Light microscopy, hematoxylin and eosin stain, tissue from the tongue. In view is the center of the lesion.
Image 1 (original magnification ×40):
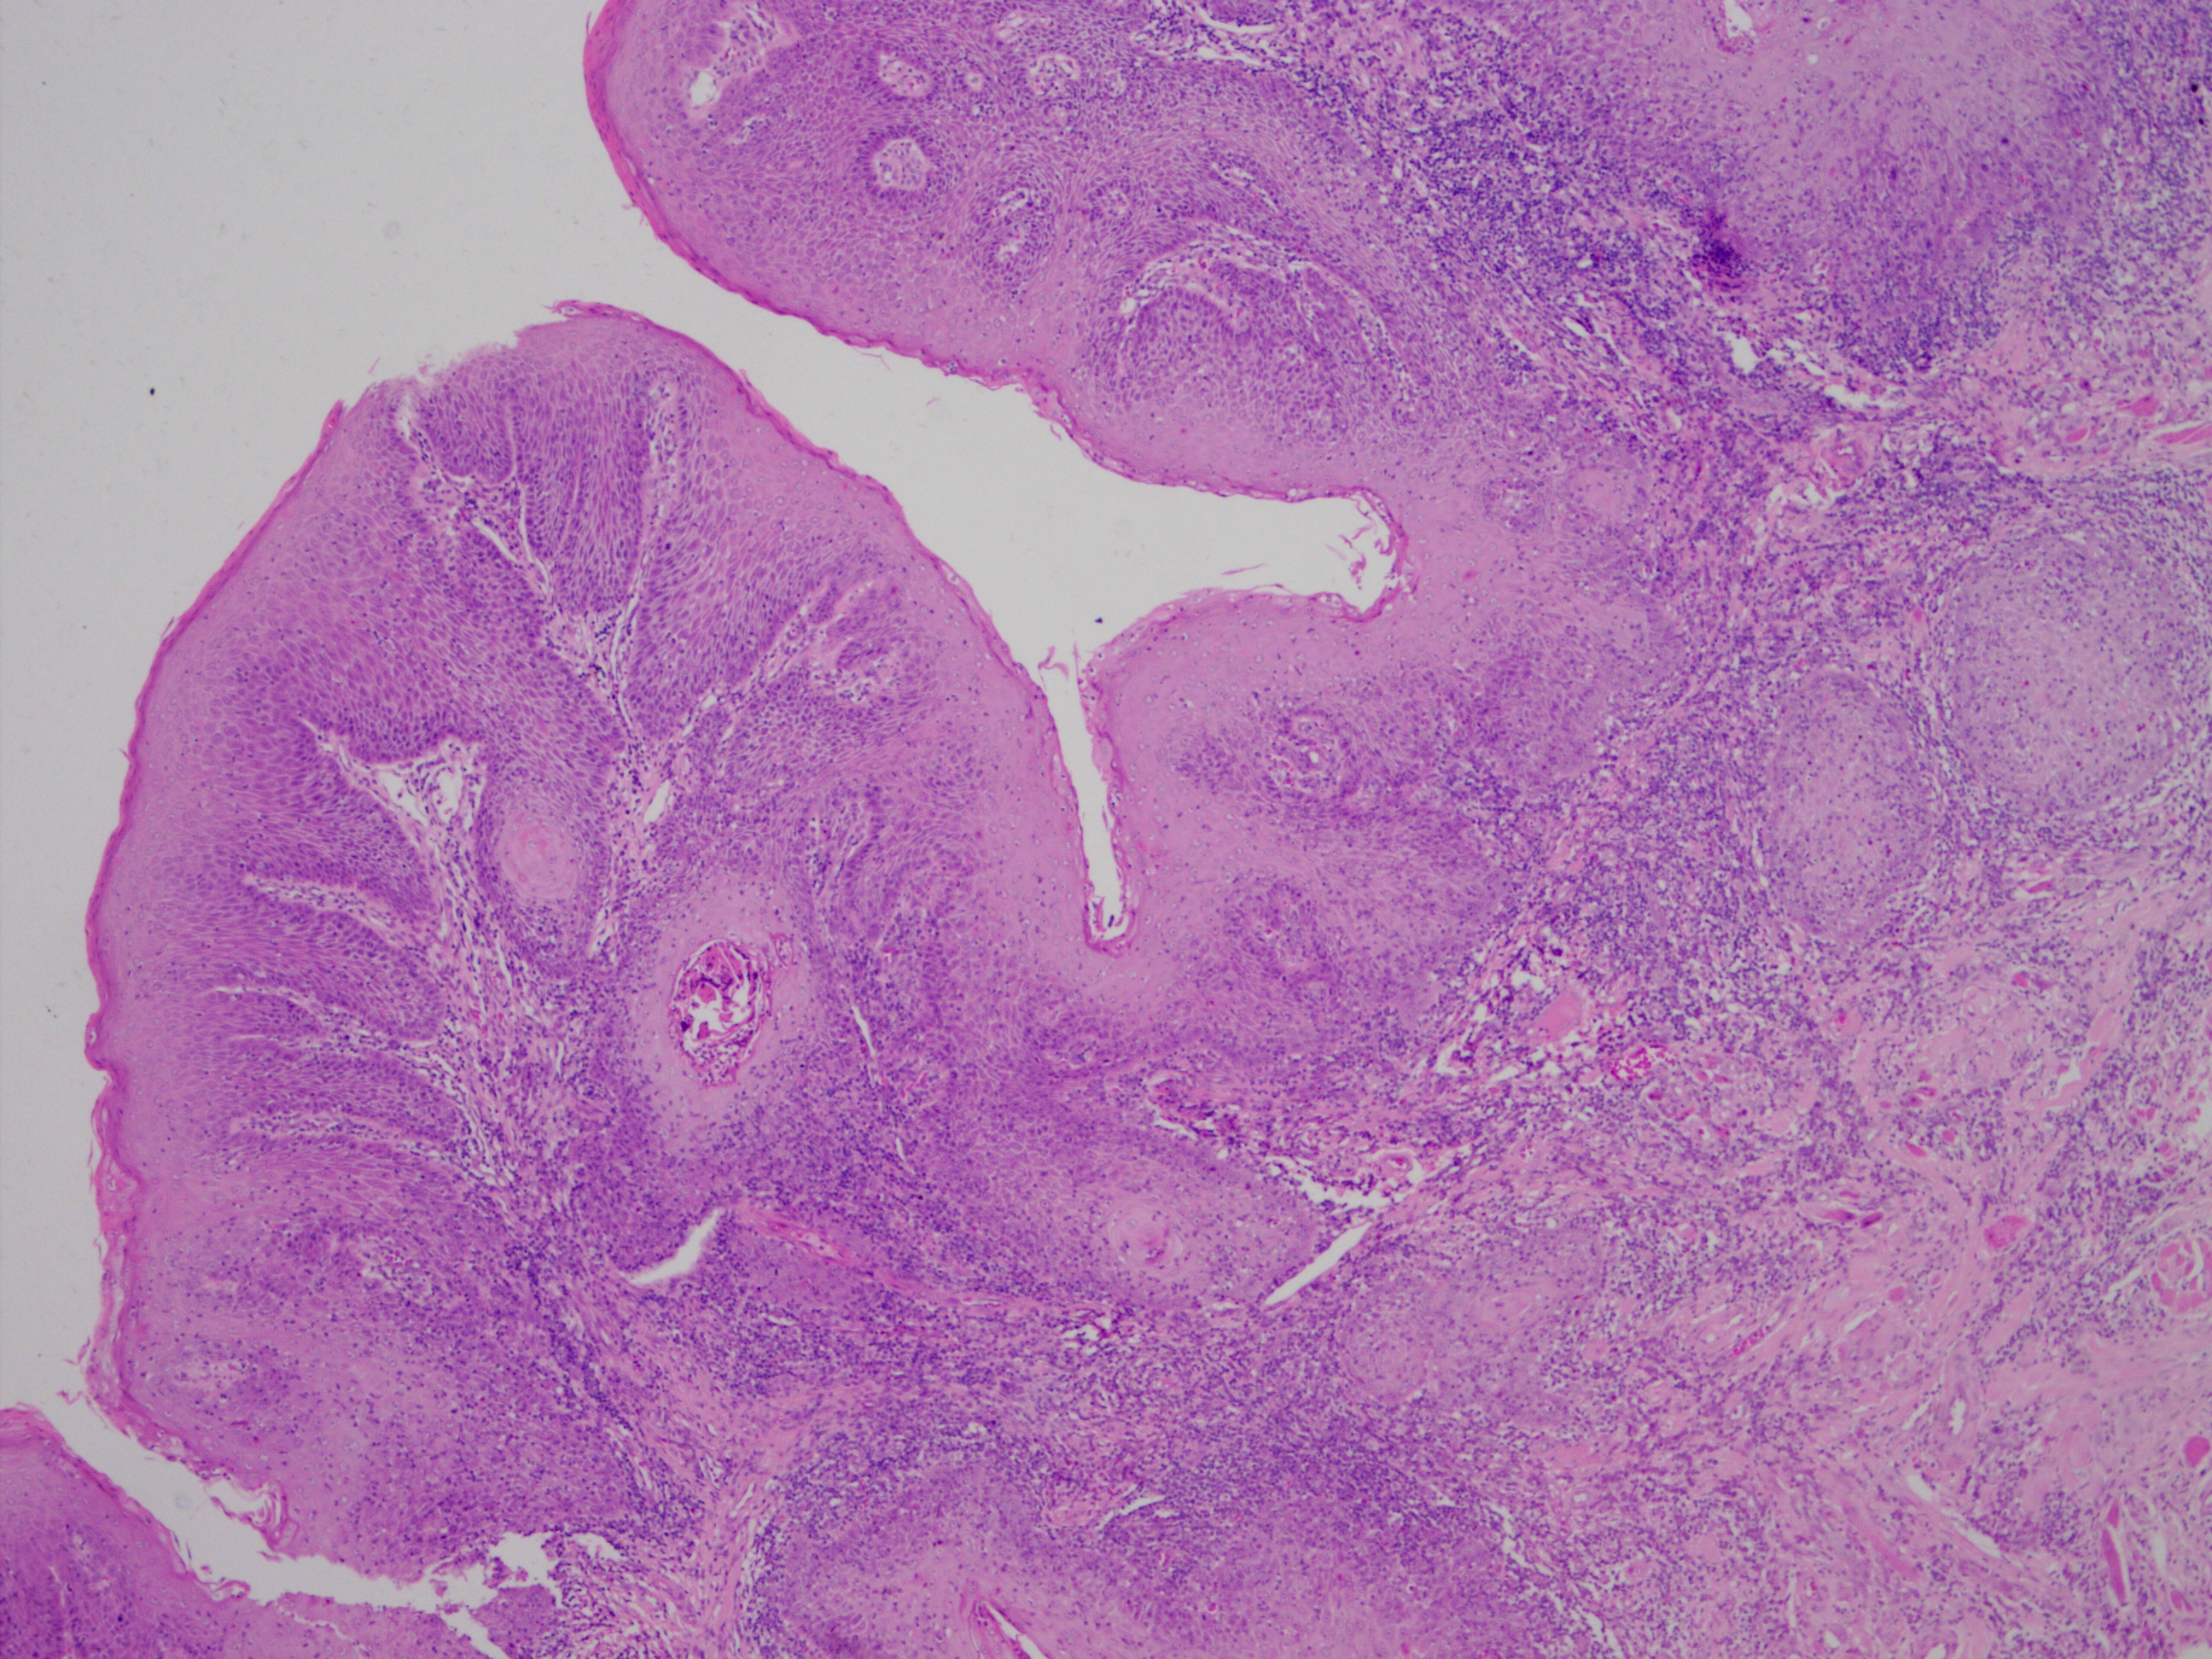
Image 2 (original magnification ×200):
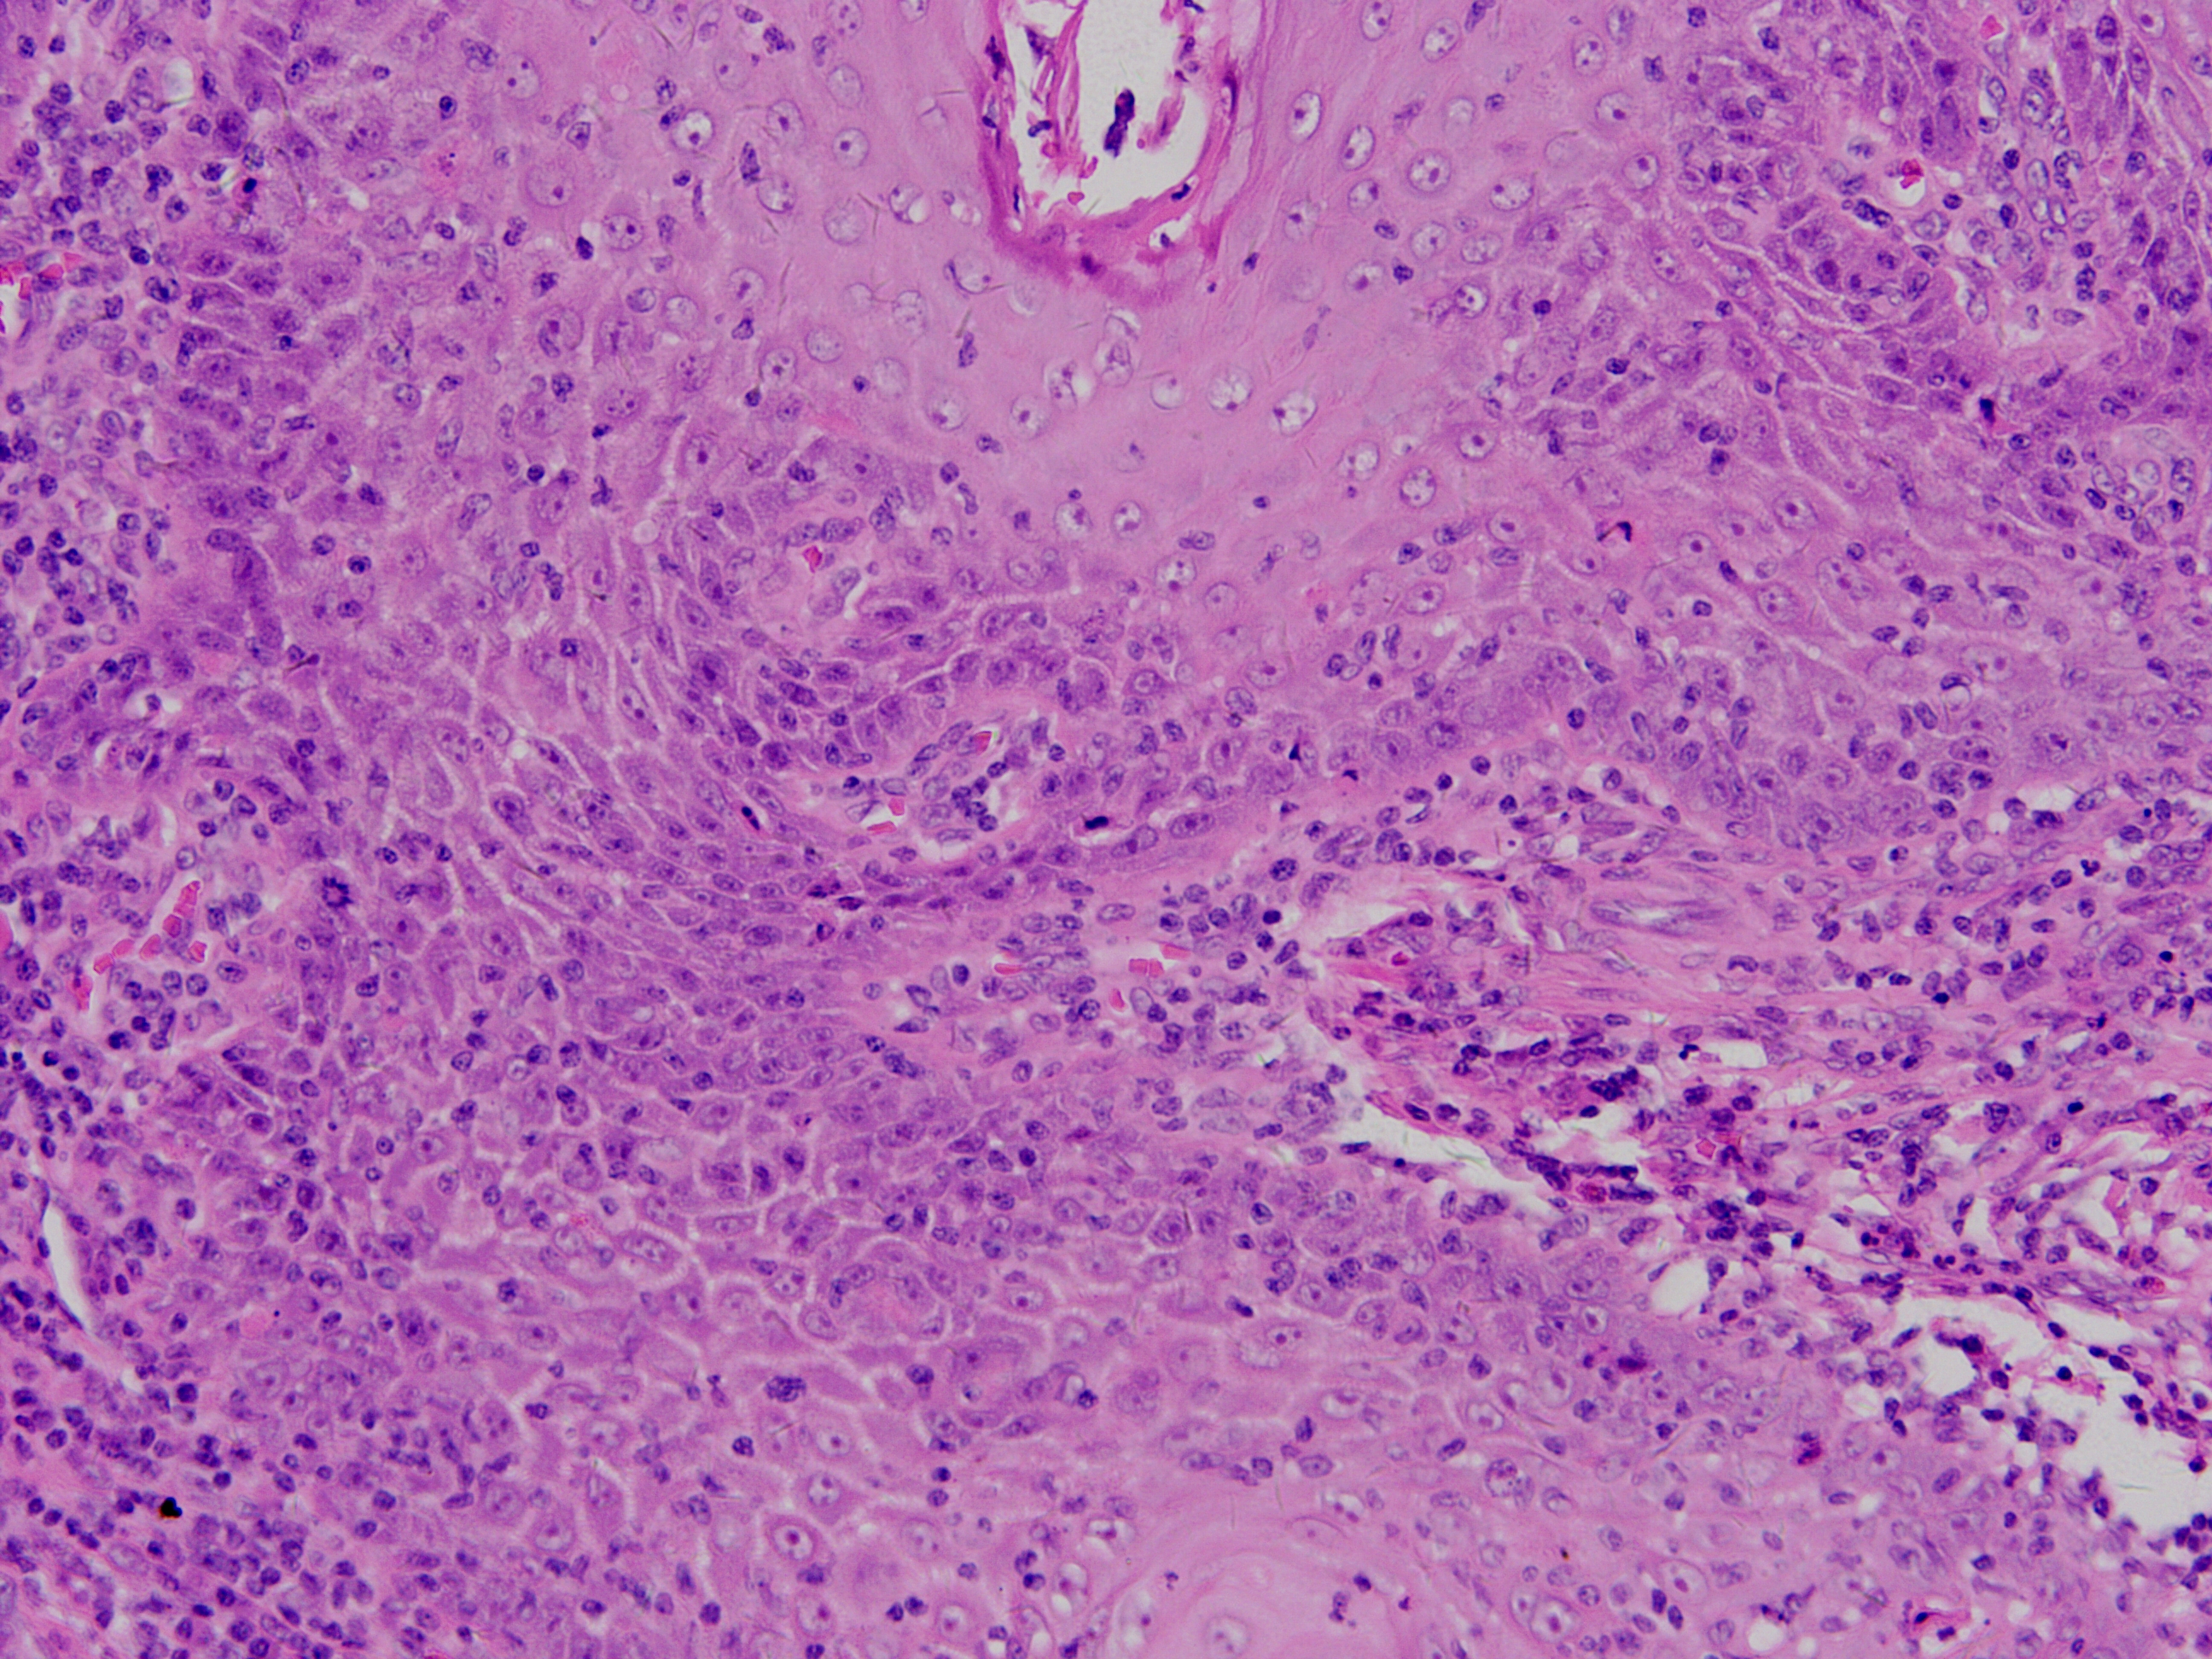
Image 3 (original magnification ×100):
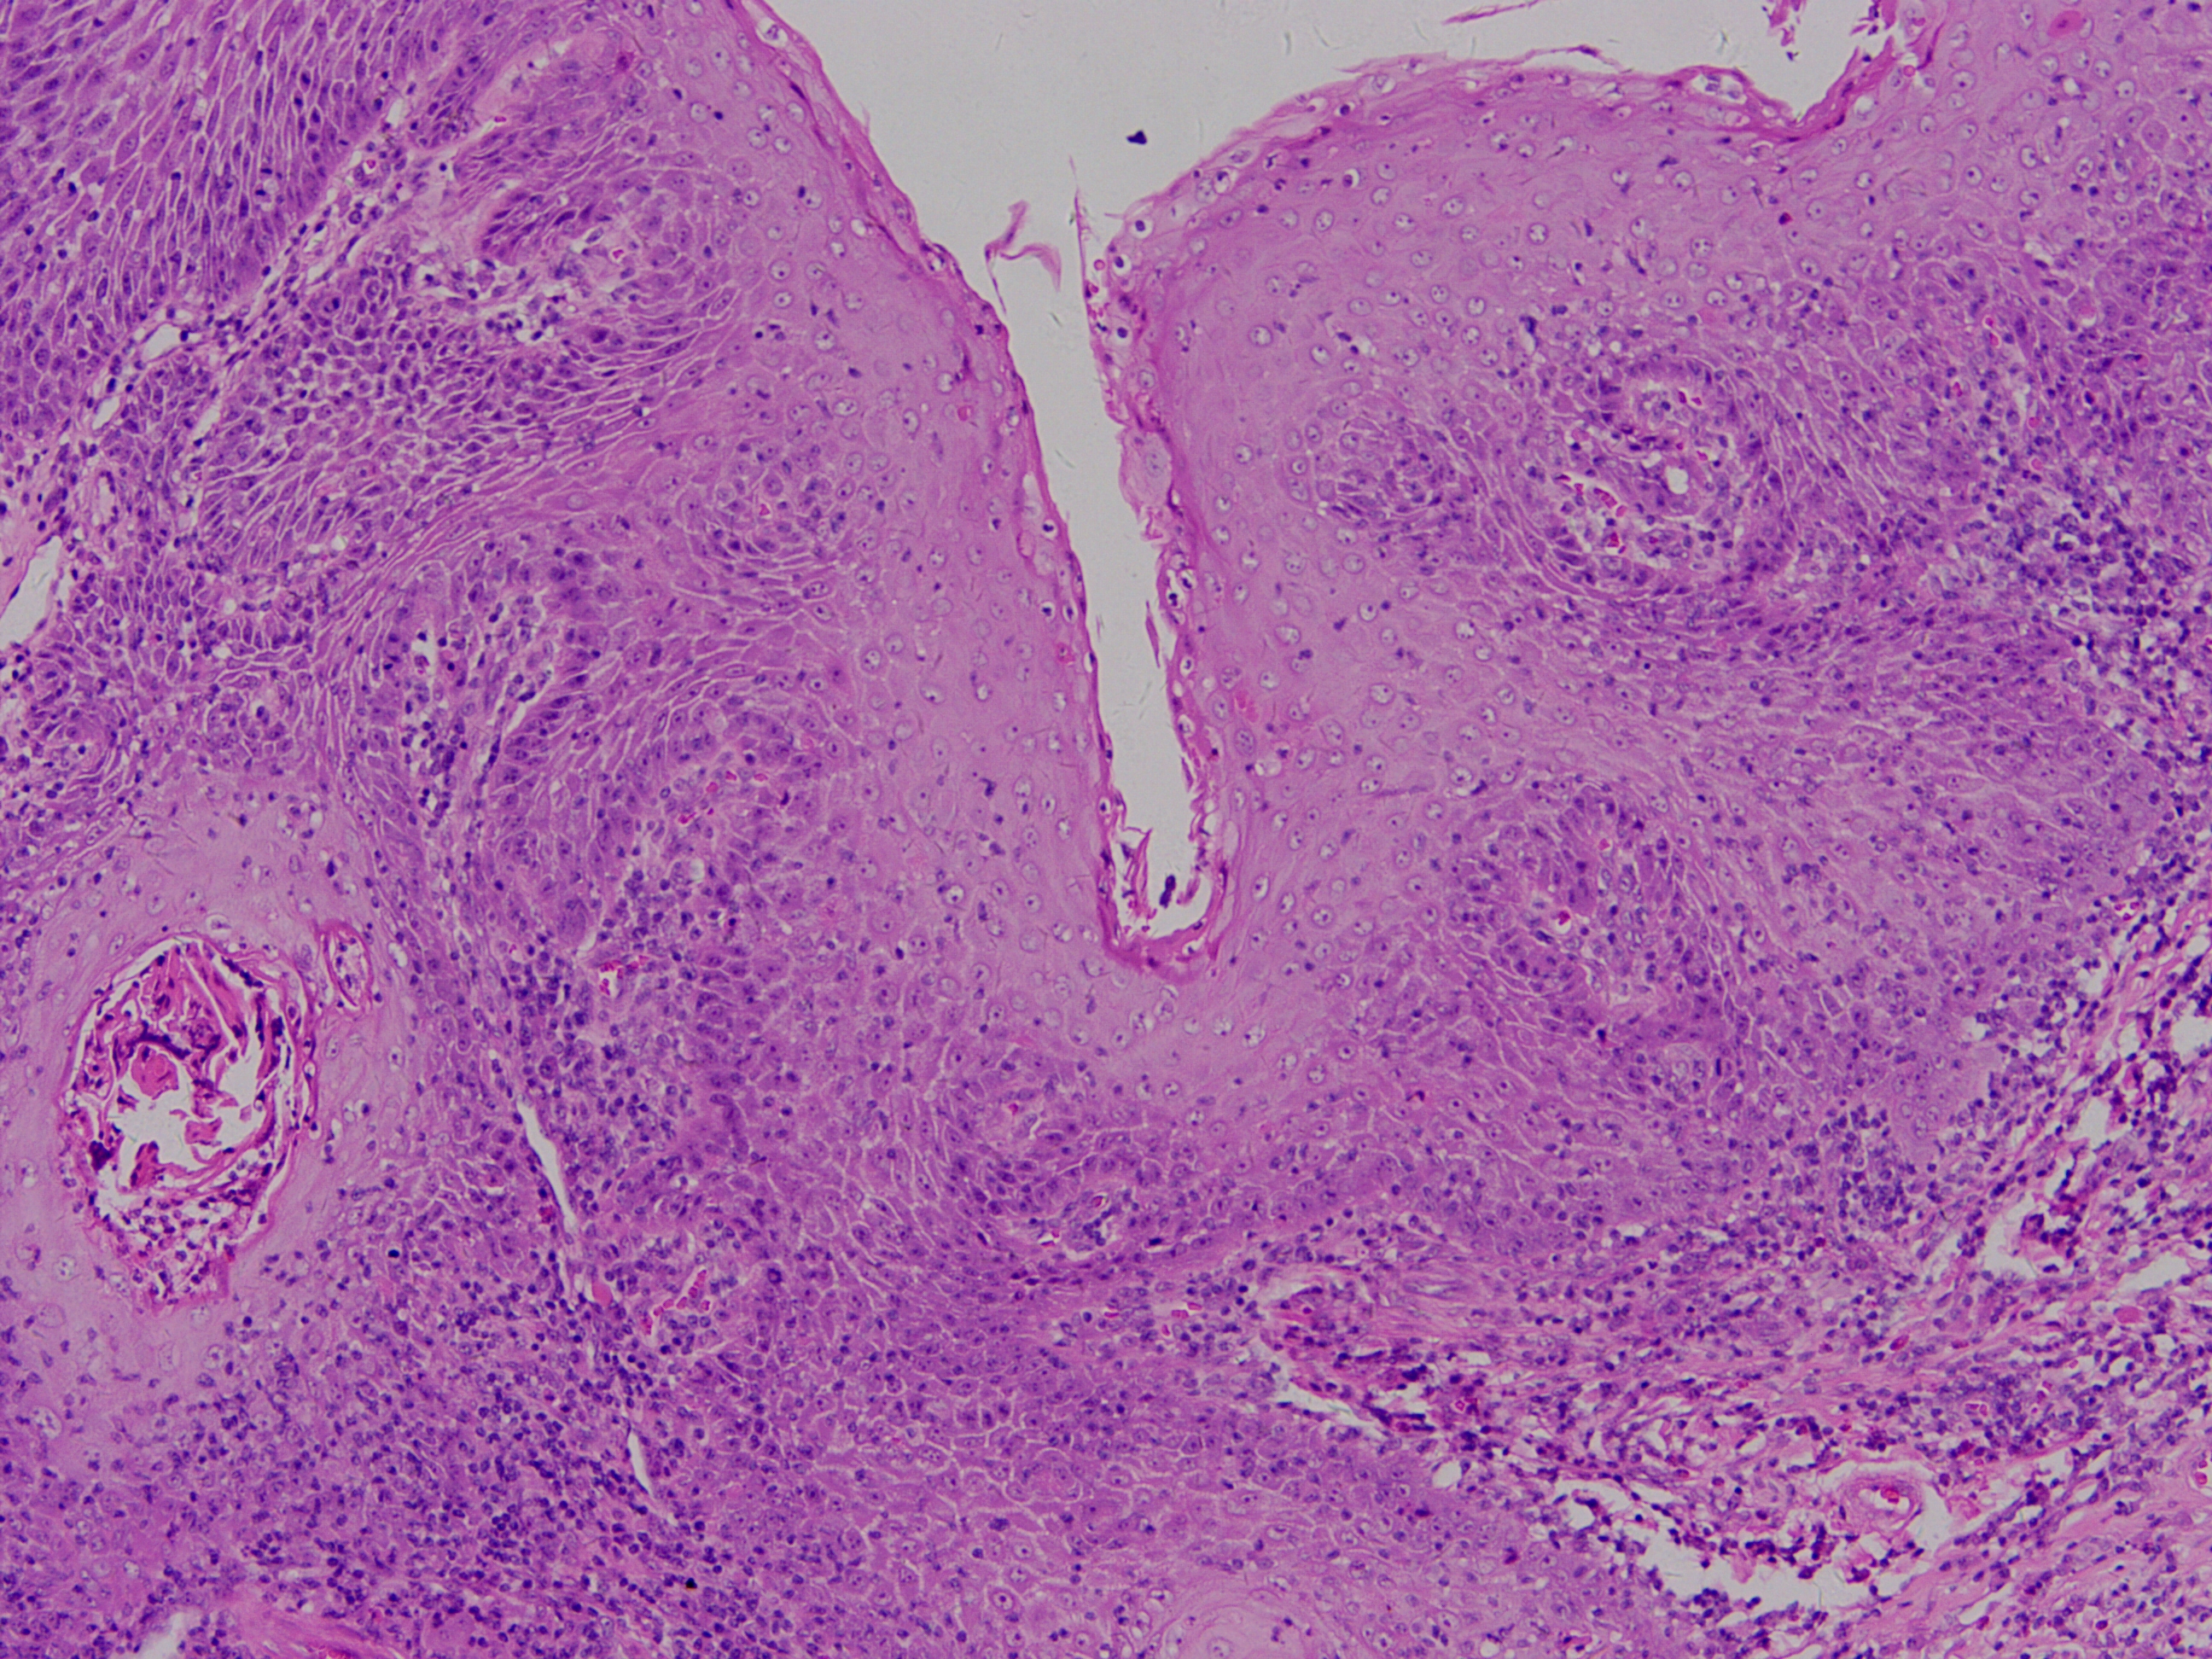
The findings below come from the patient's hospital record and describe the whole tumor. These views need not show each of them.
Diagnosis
Squamous cell carcinoma (SCC), moderately differentiated.
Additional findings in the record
The record does not list vascular invasion, perineural invasion or metastasis to head and neck lymph nodes. The resection margin was recorded as negative.